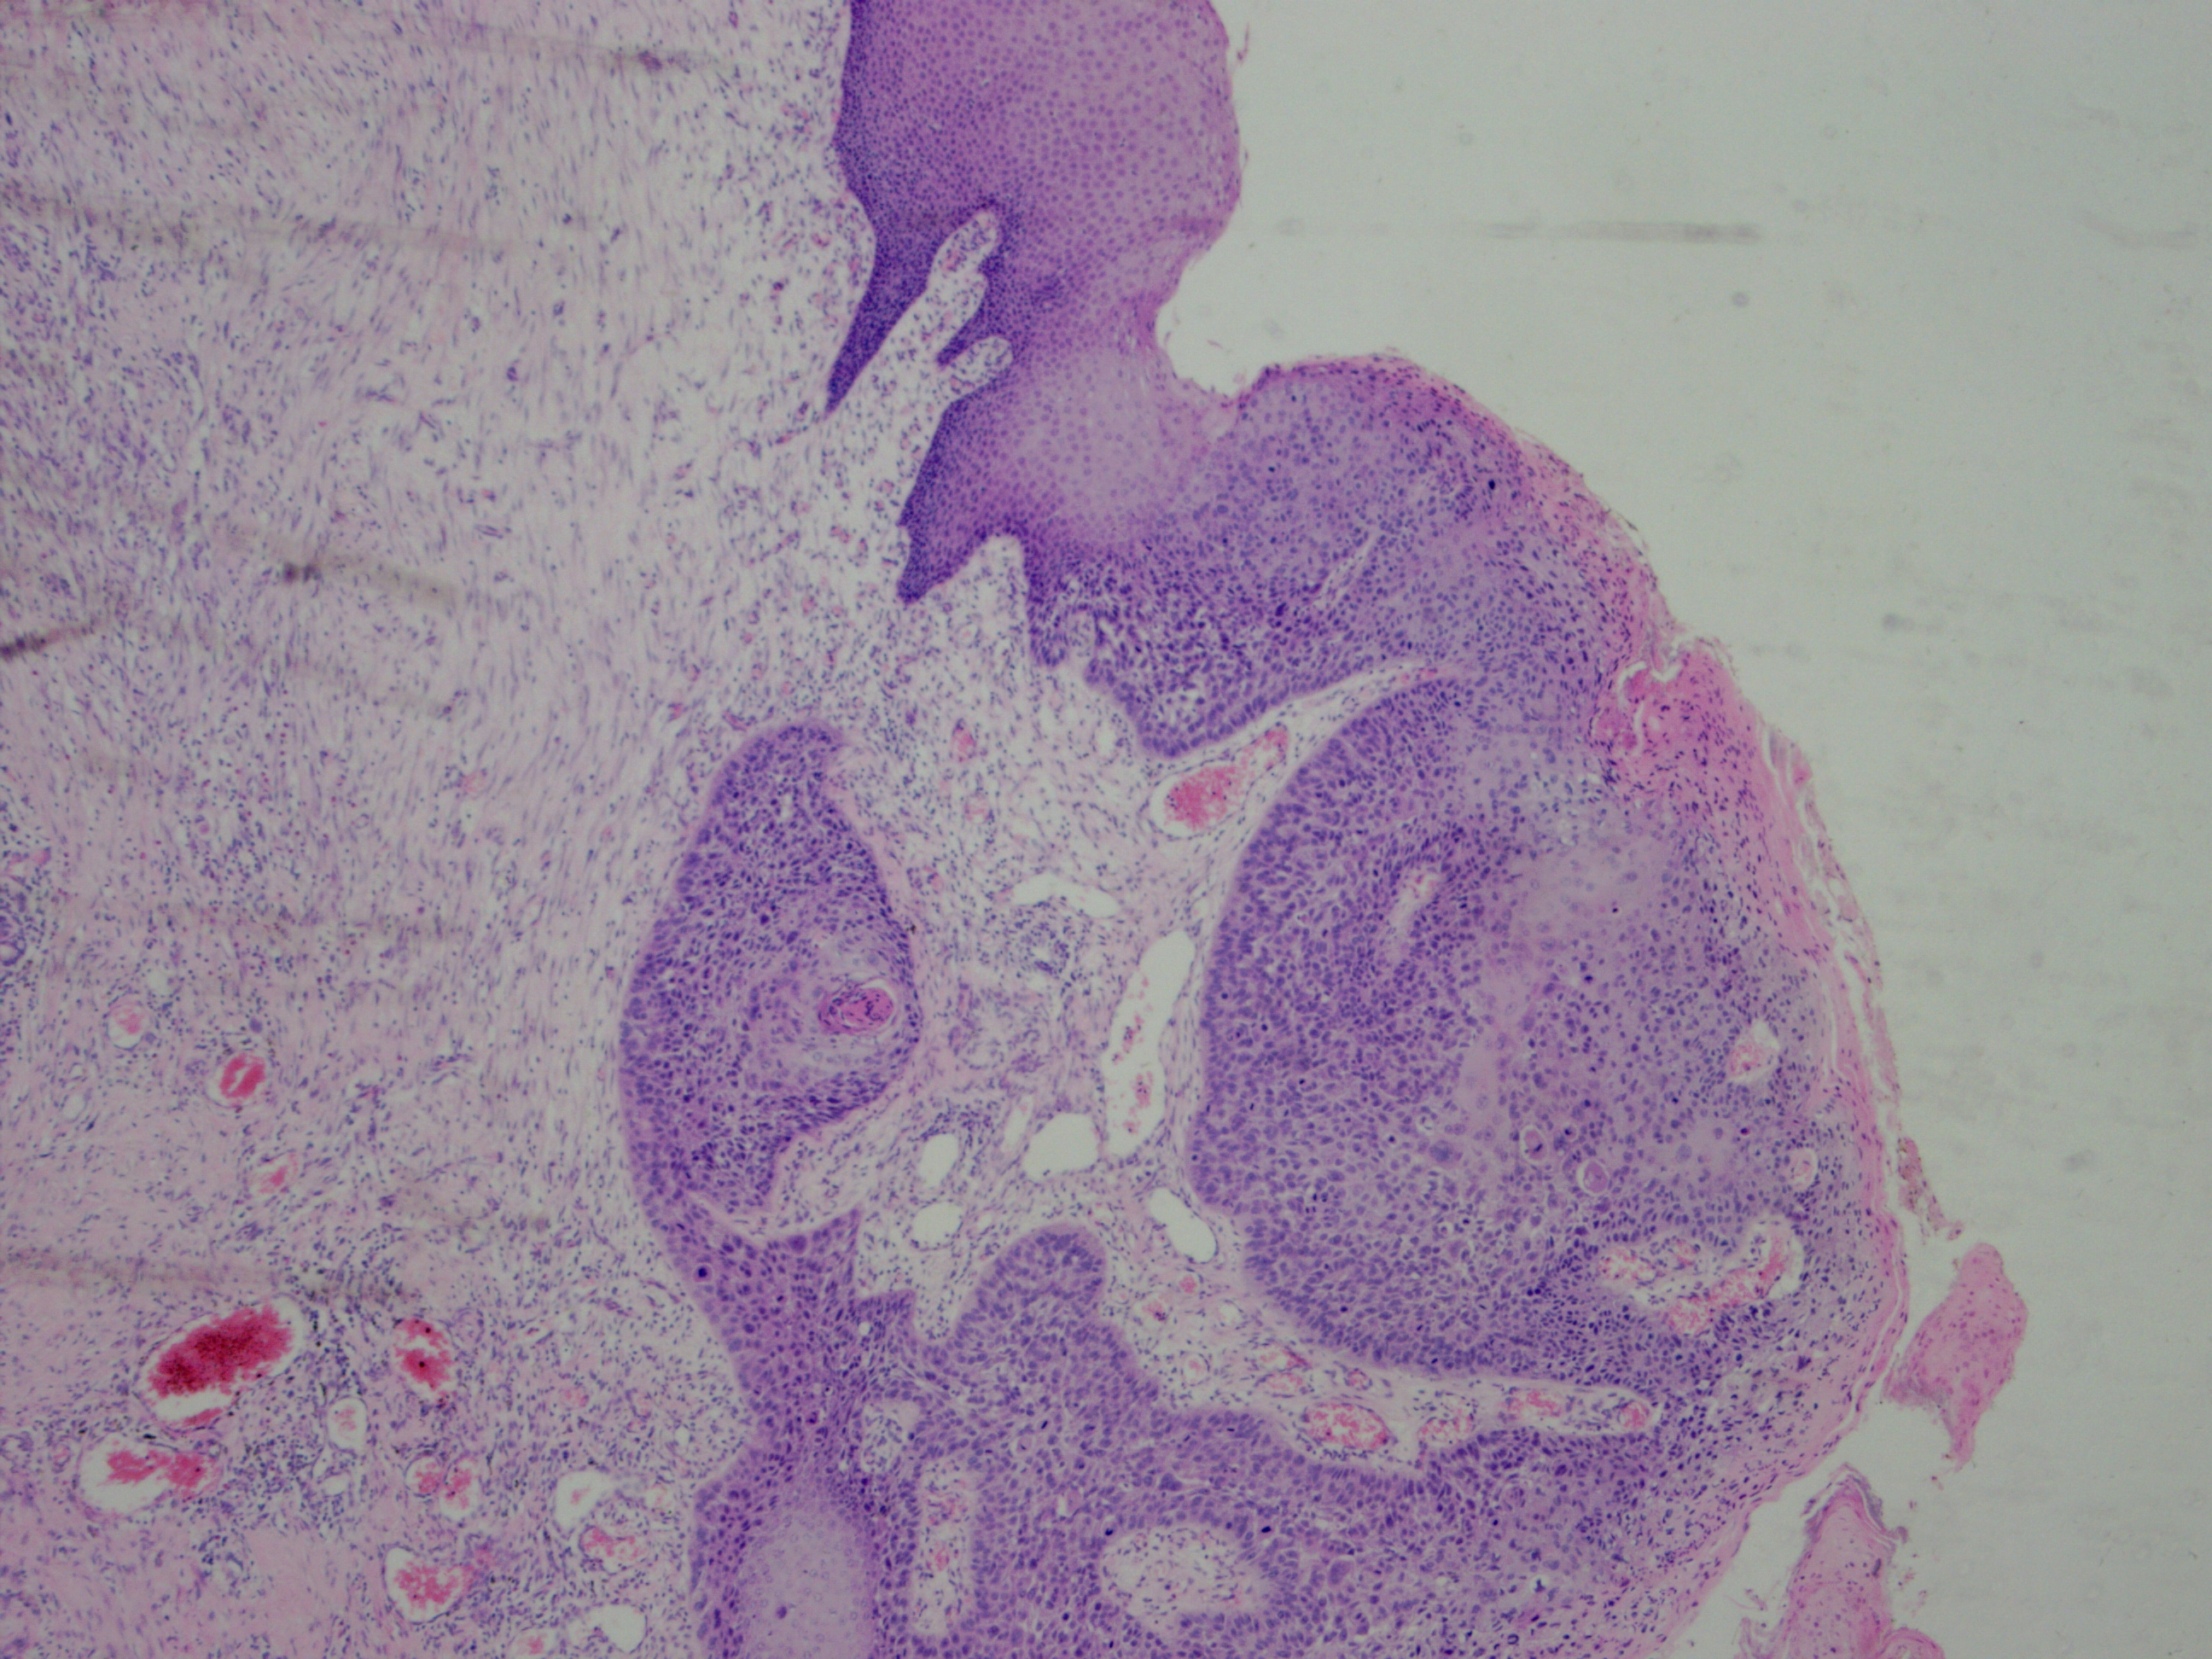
(H&E, ×40)
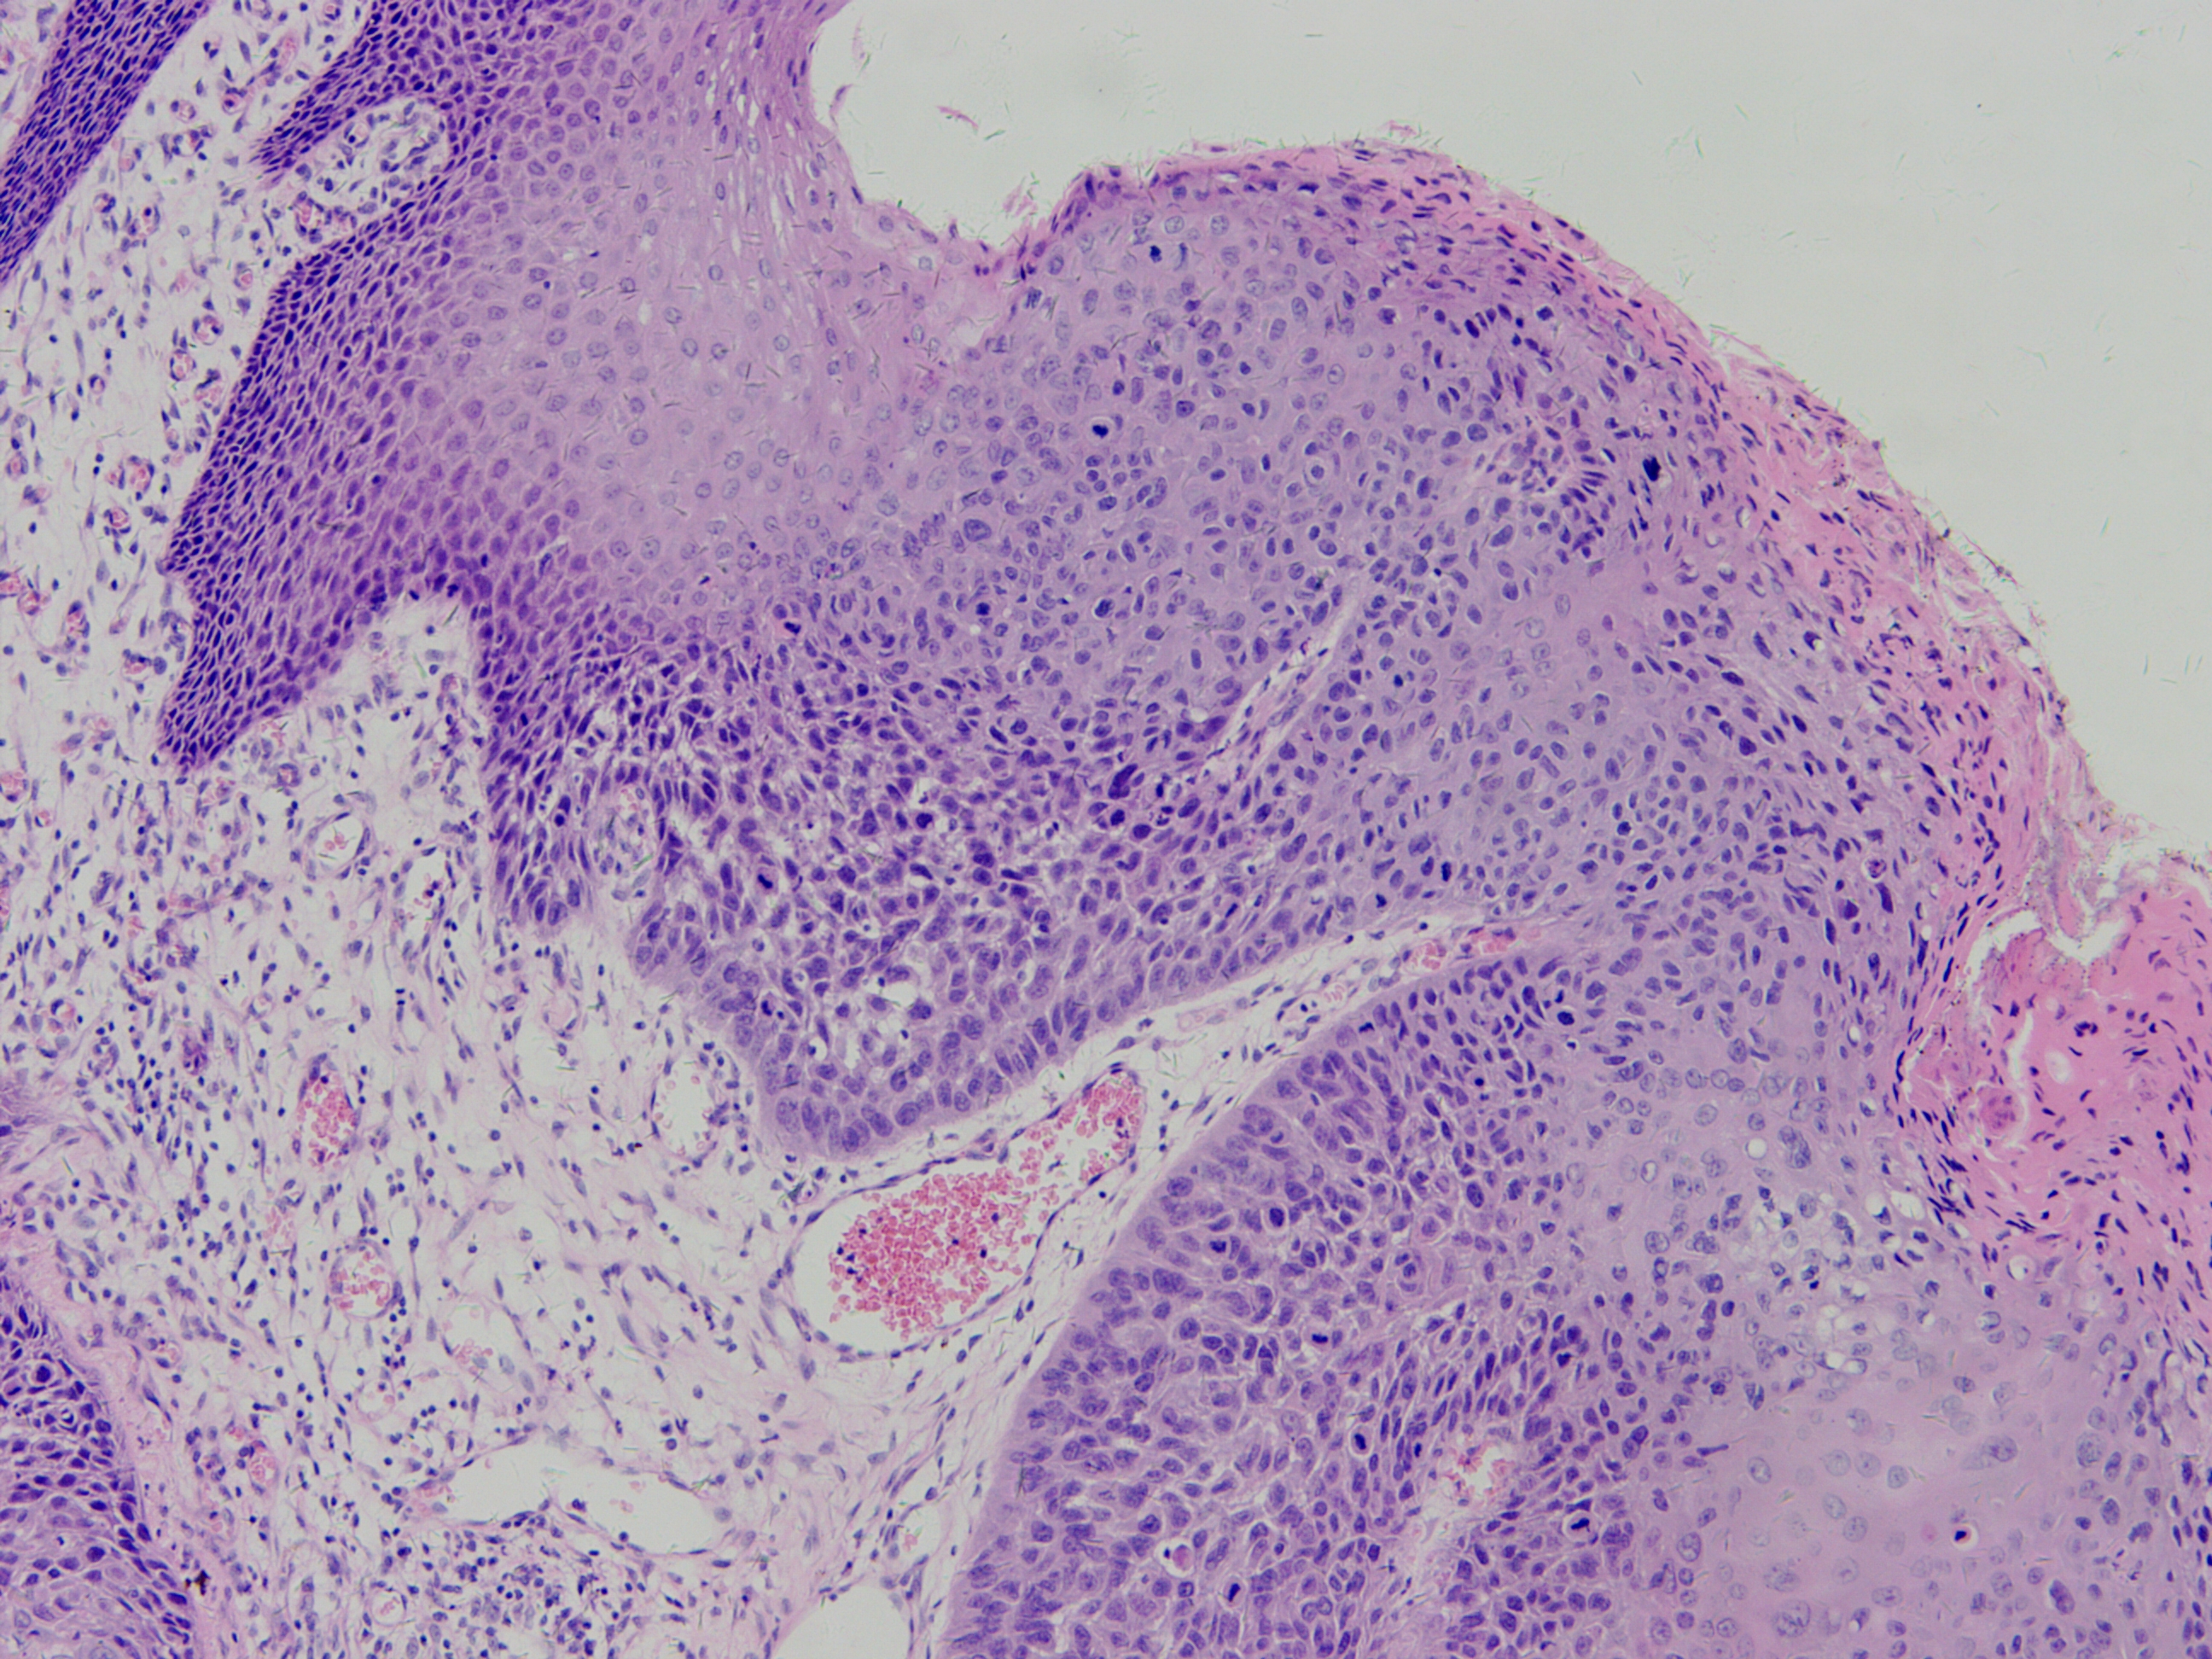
(H&E, ×100)
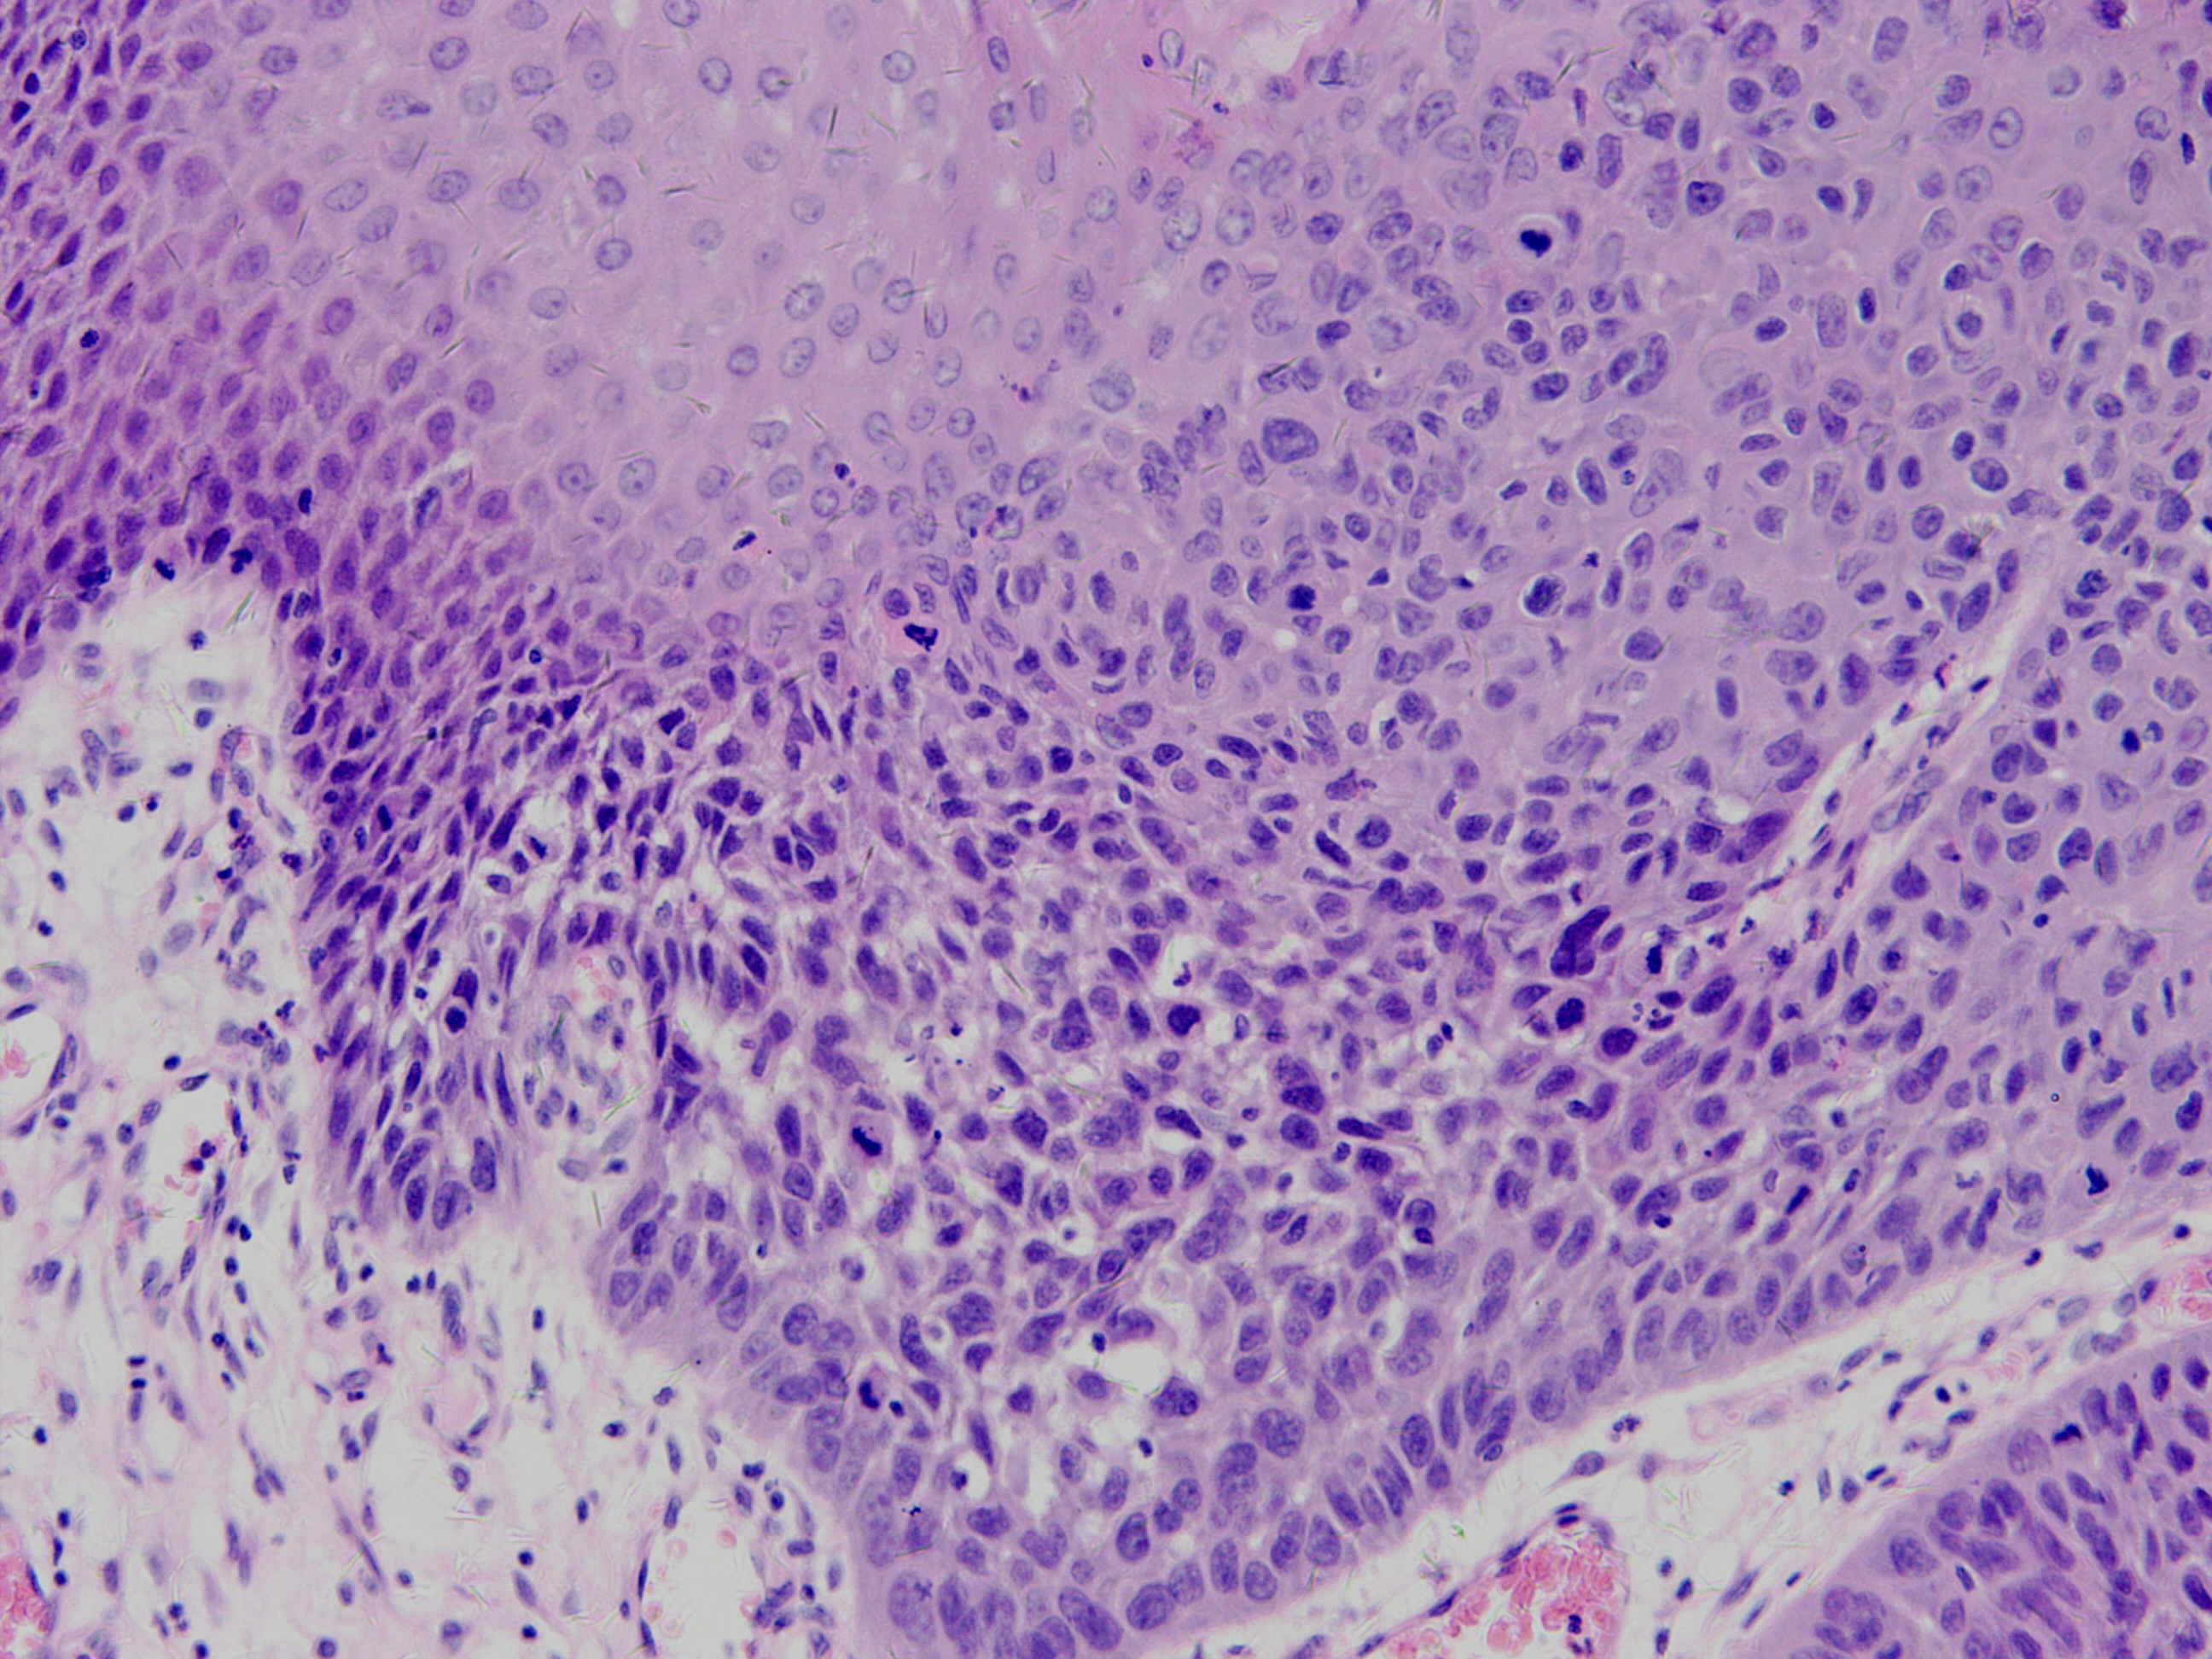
(H&E, ×200)
Paraffin section from the tongue, H&E: three views of one area from the tumor.
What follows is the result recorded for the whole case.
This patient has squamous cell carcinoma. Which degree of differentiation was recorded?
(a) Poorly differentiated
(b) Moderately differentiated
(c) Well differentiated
Well differentiated (option c).